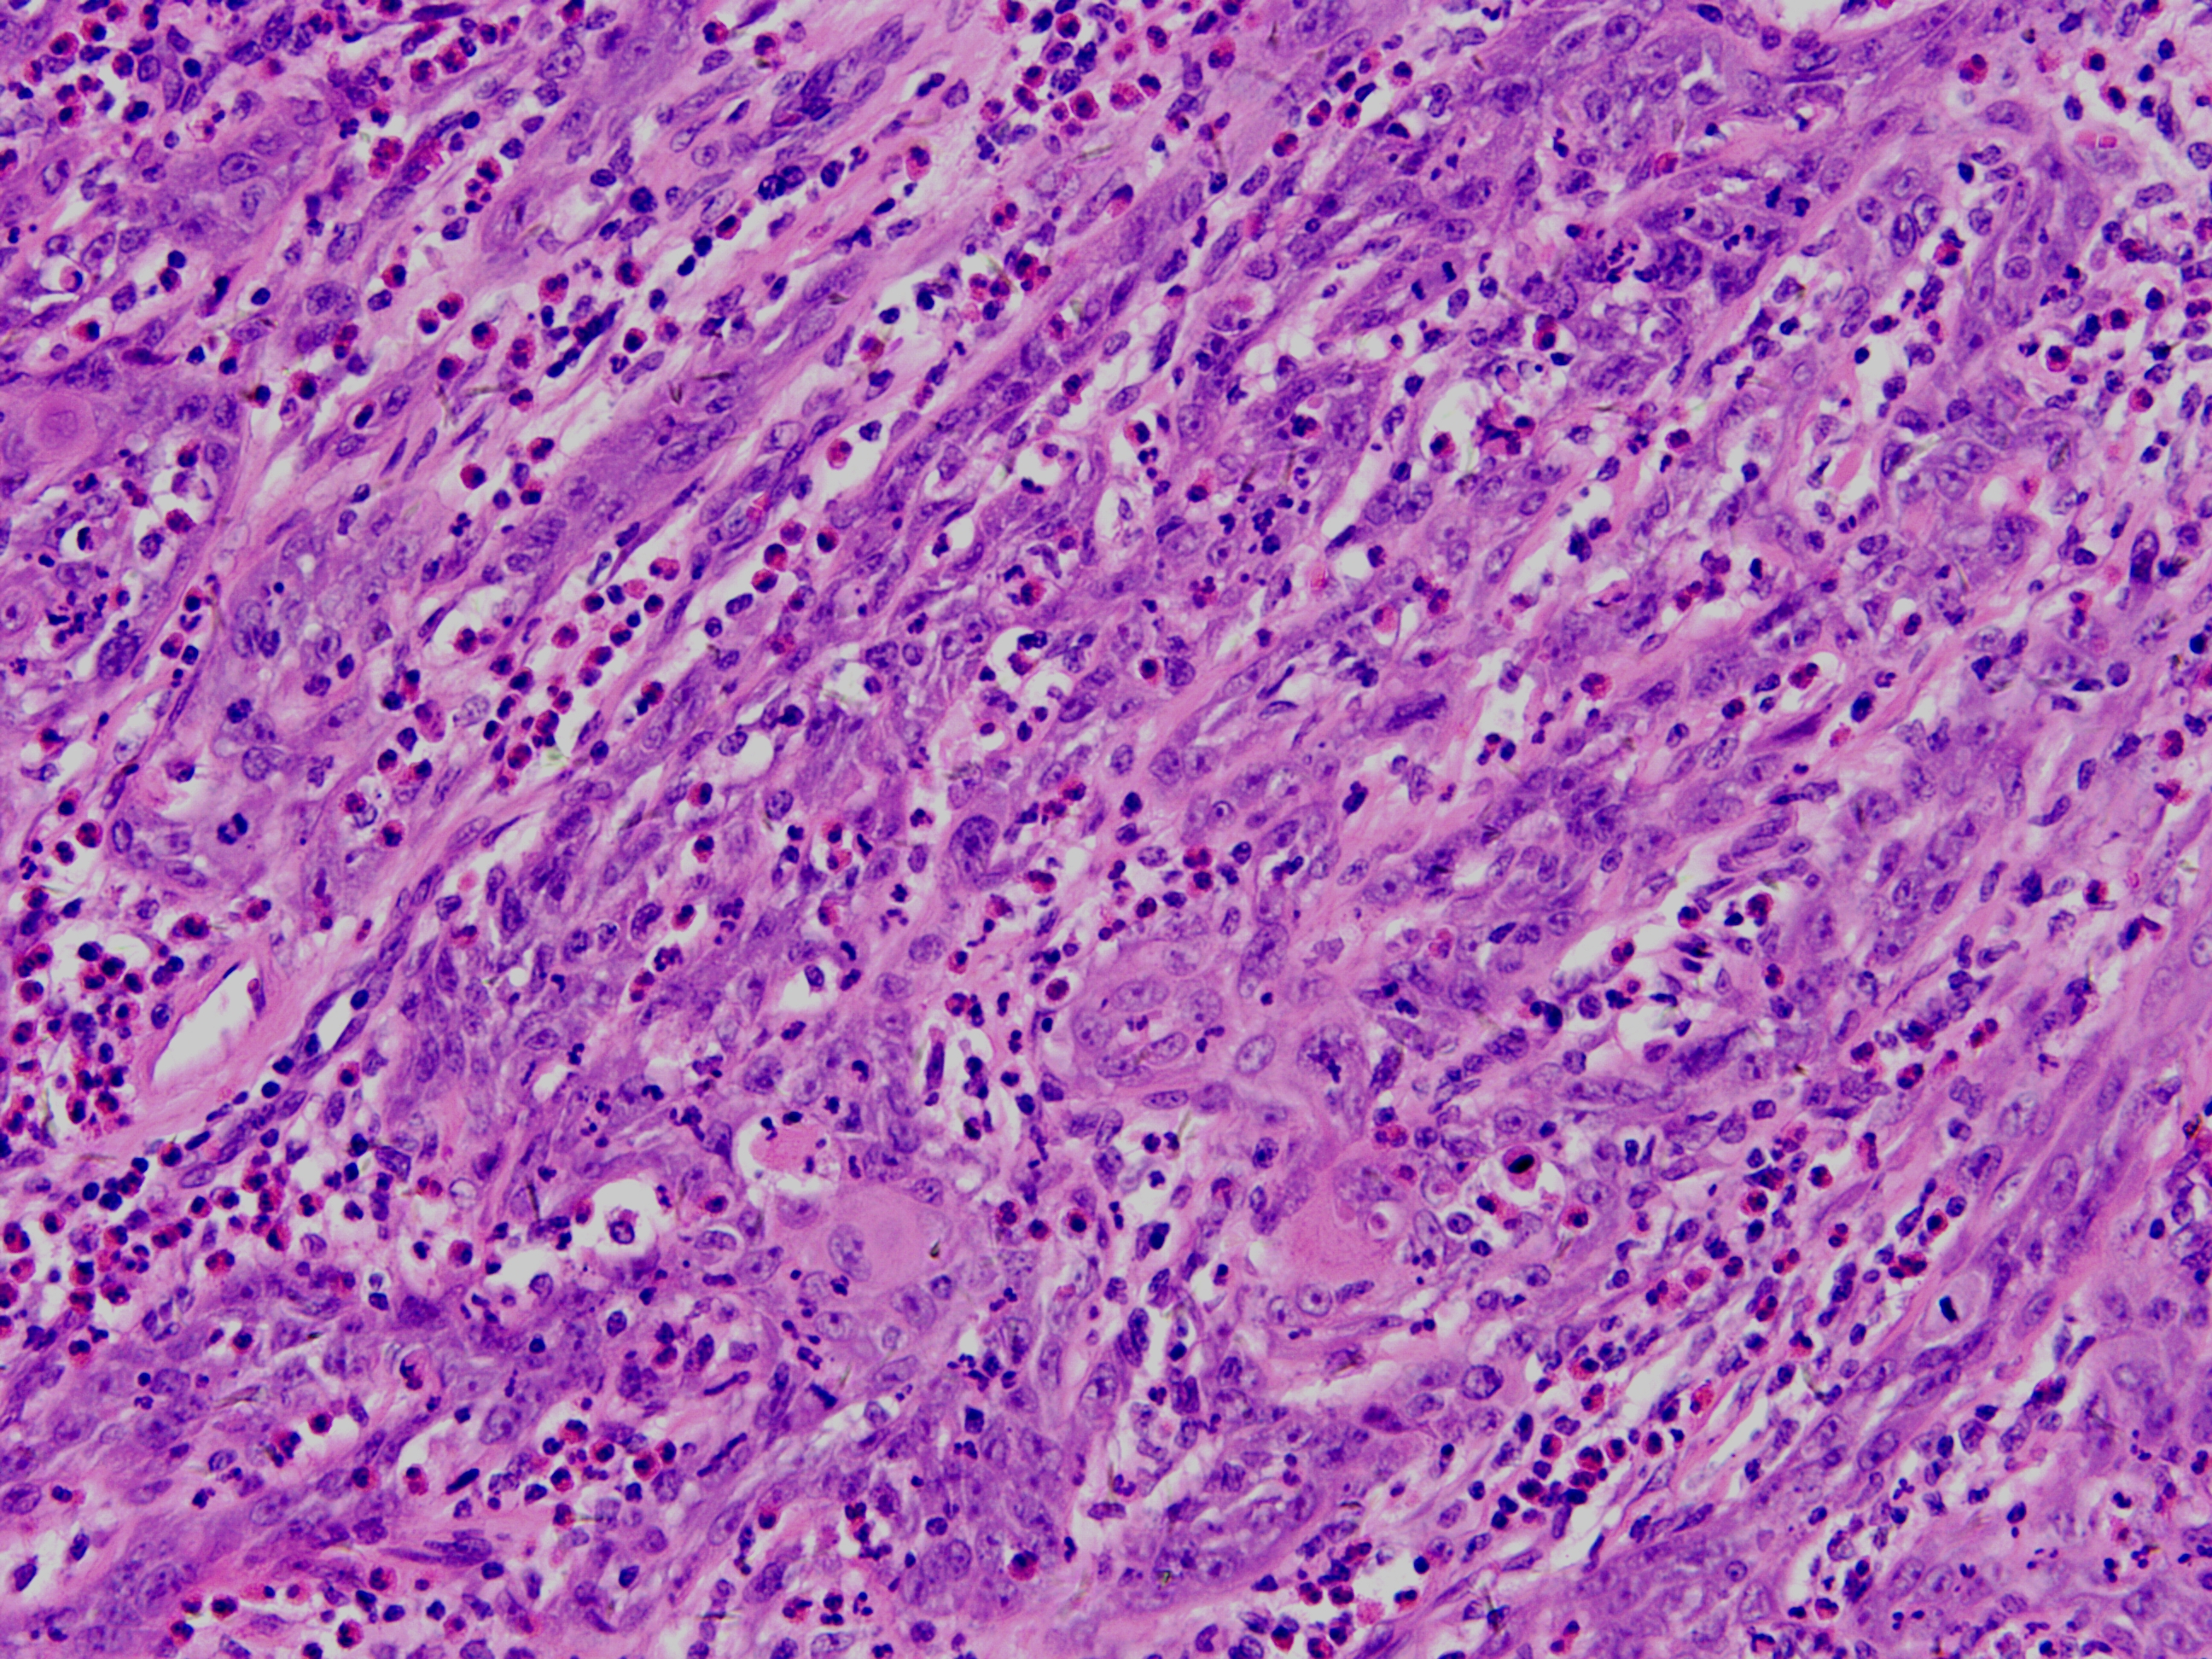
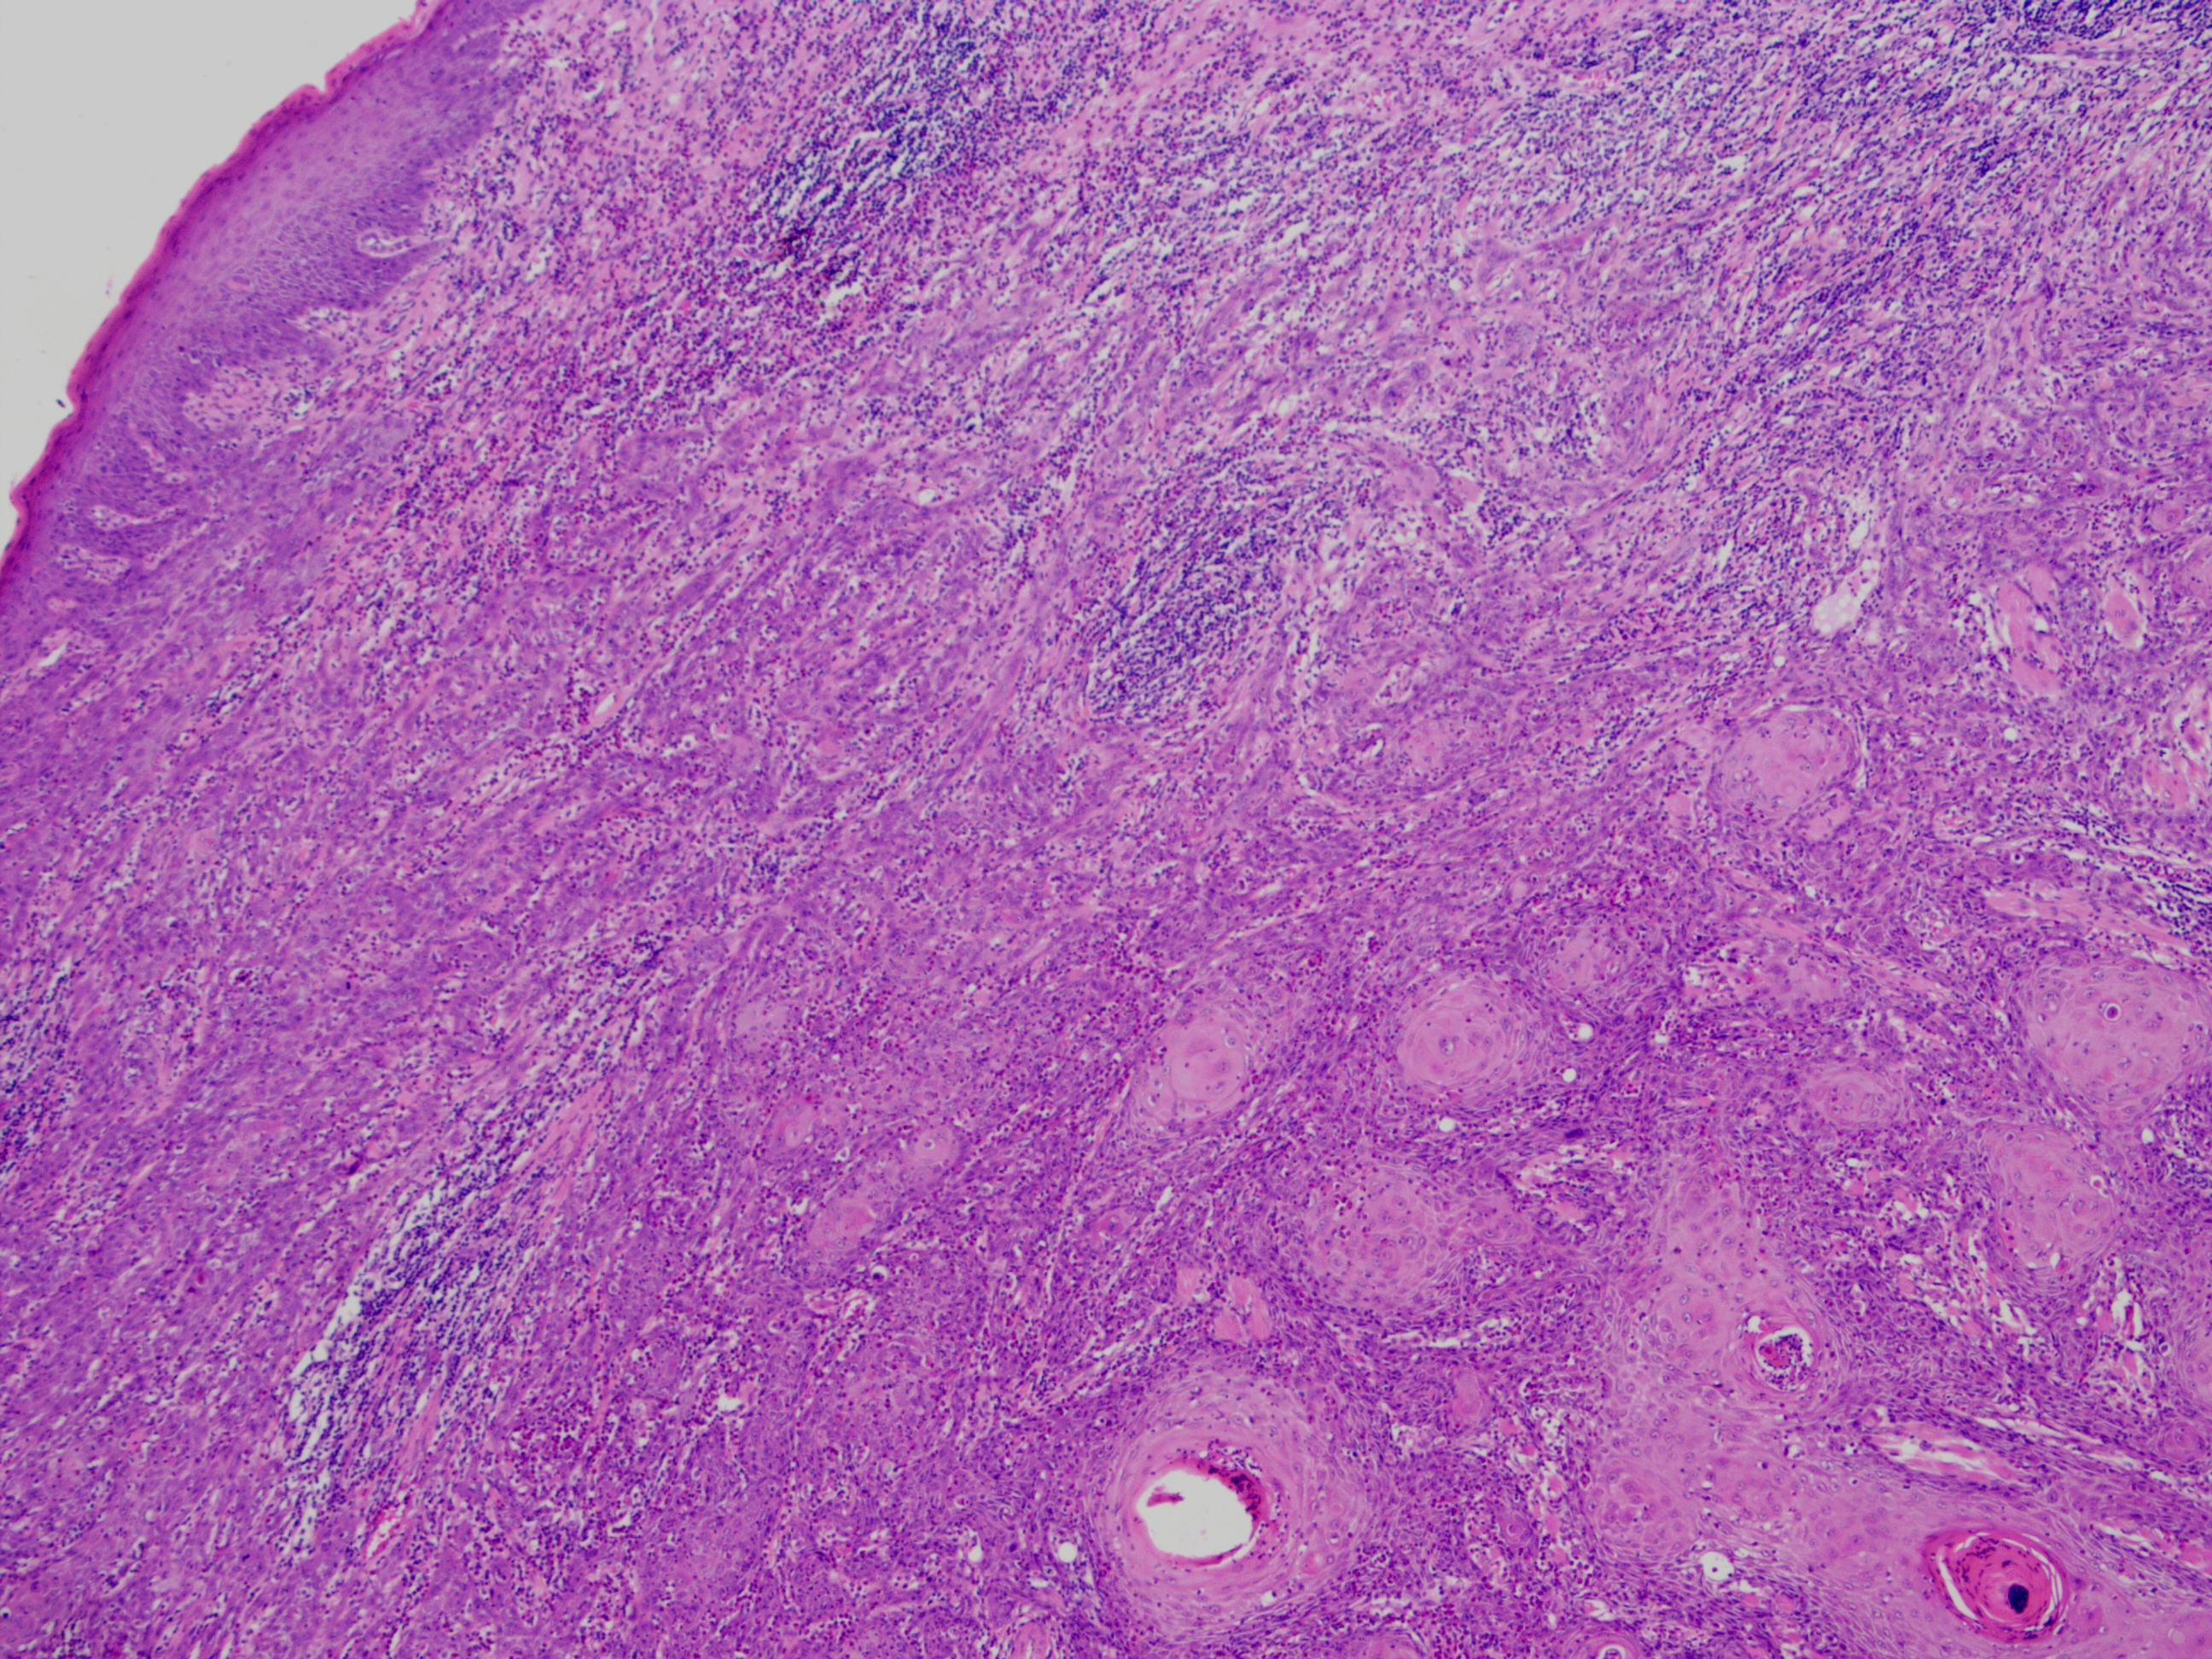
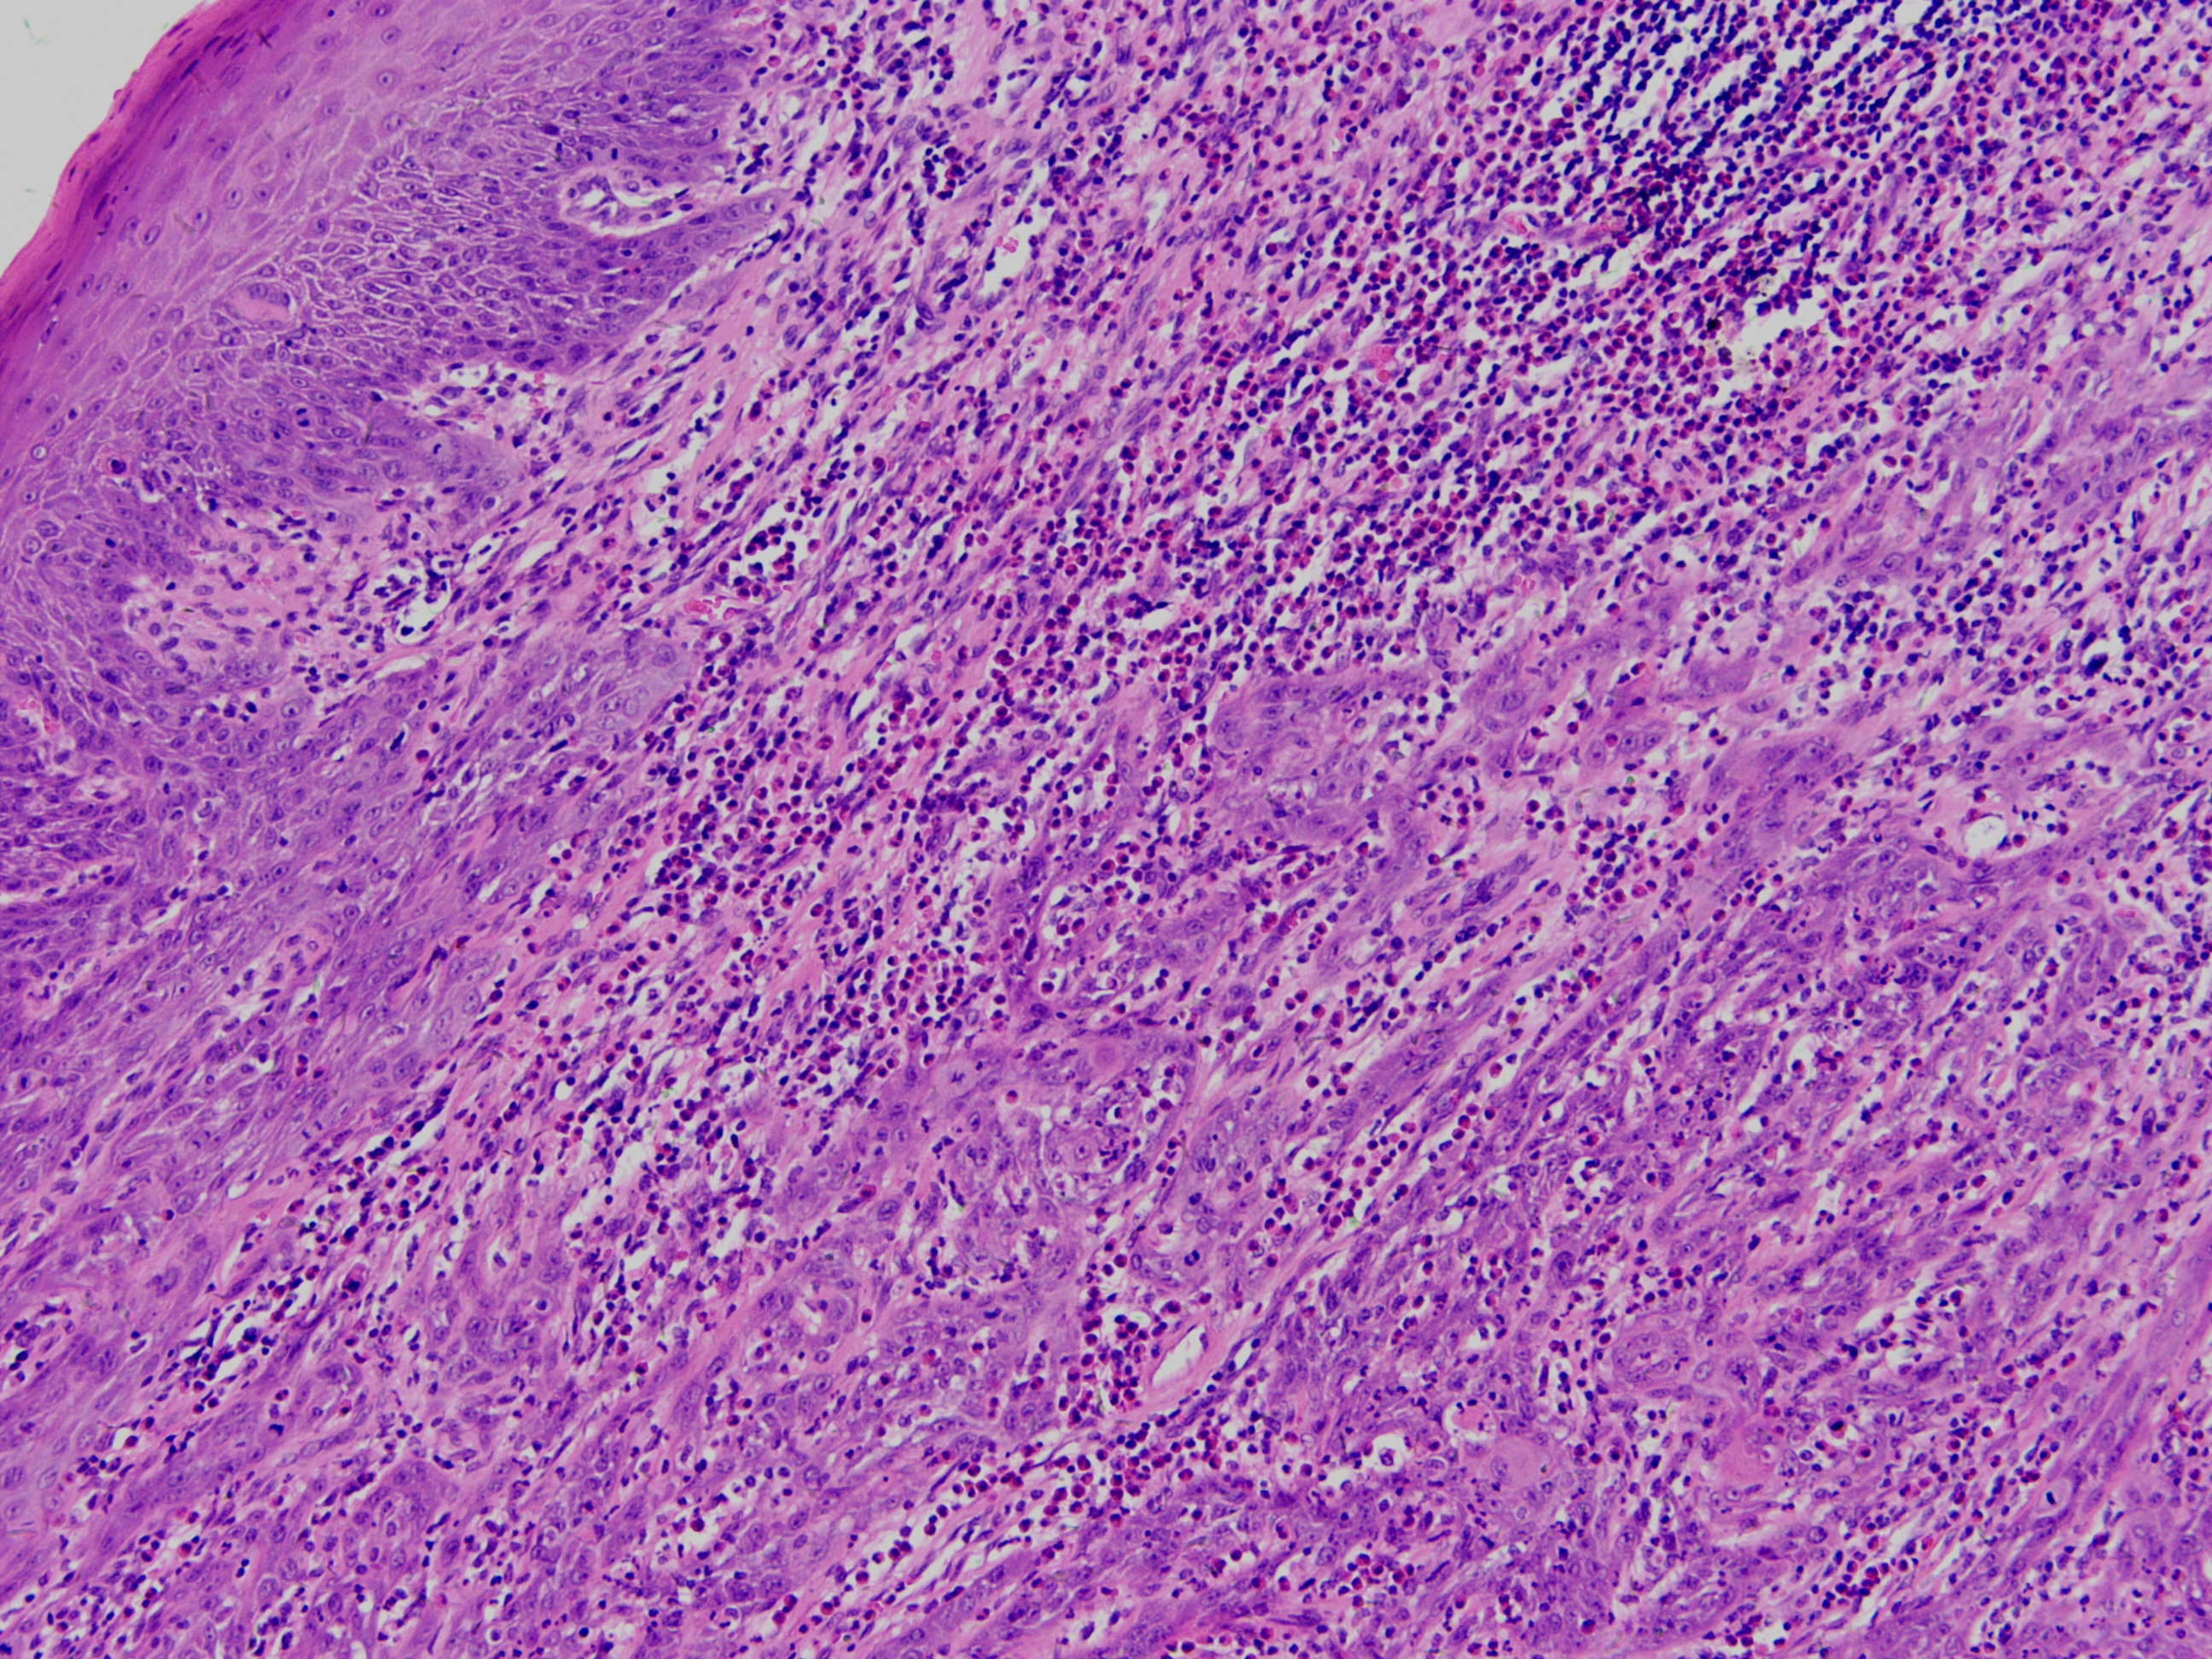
Three microscope photos at ×200, ×40 and ×100, in that order: a lesion removed from the tongue, stained with H&E, showing the tumor.
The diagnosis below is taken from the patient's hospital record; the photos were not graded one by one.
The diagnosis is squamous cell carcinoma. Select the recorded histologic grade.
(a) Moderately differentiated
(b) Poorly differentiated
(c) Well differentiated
Moderately differentiated (option a).